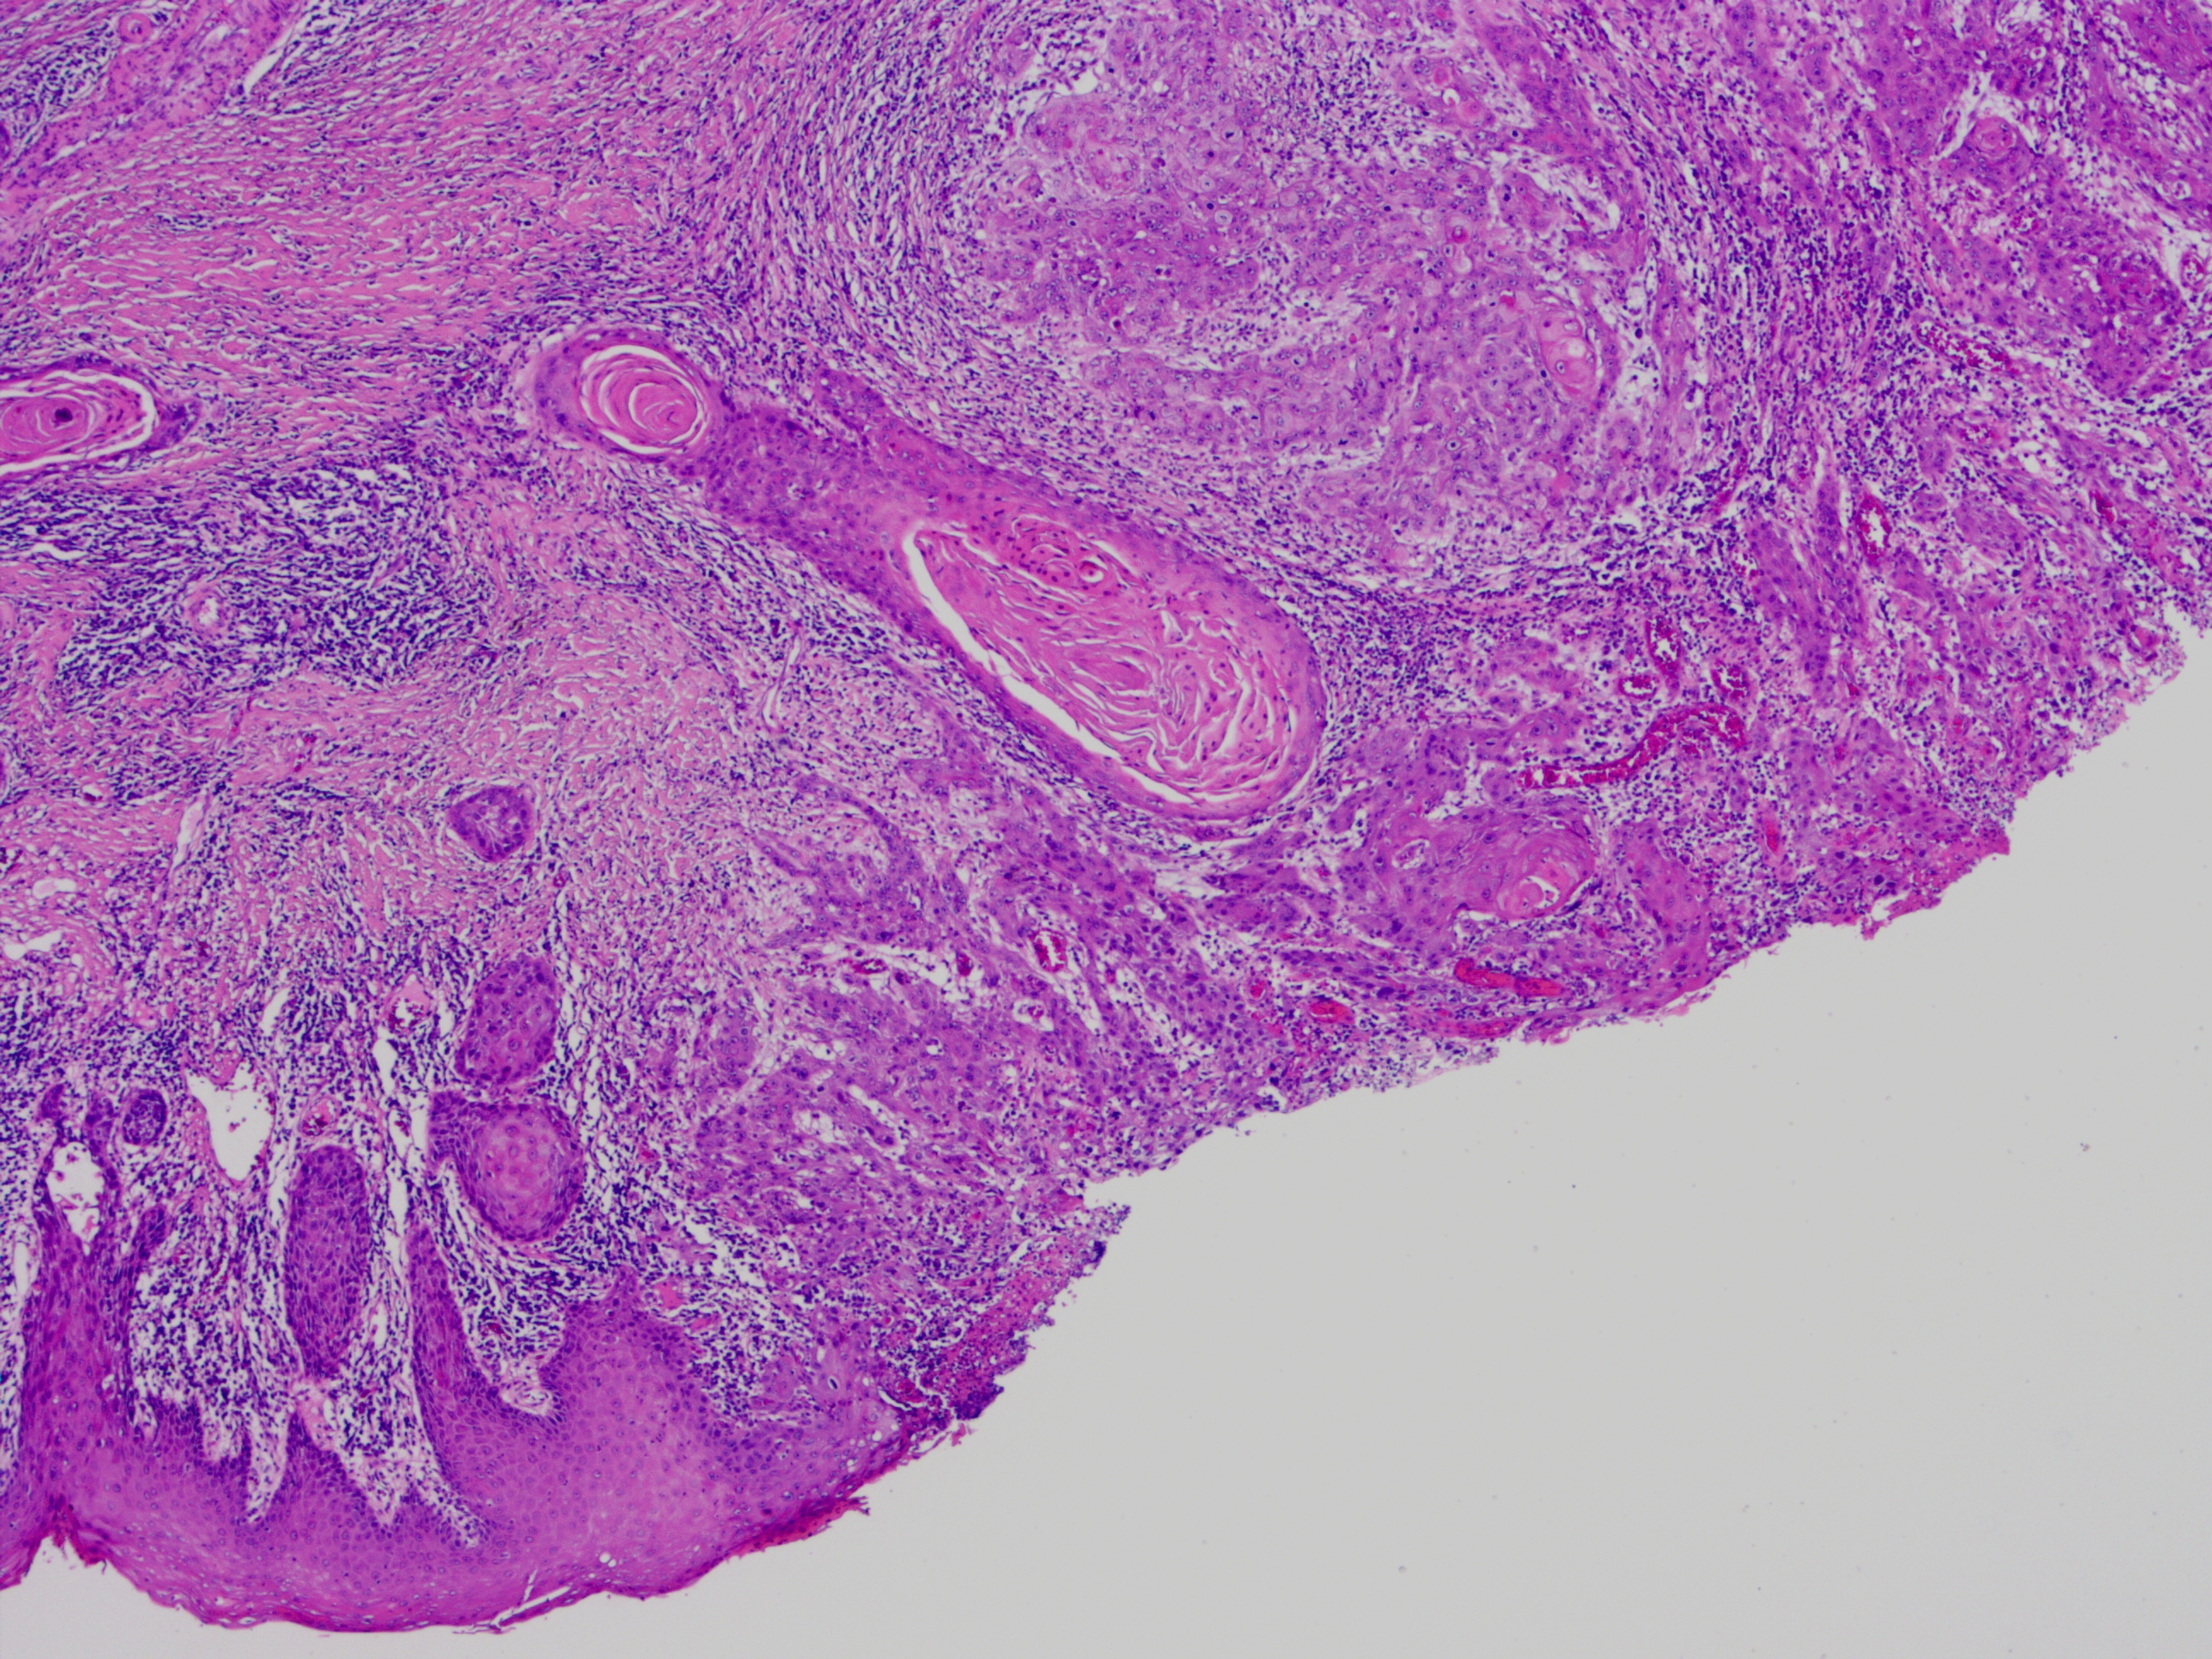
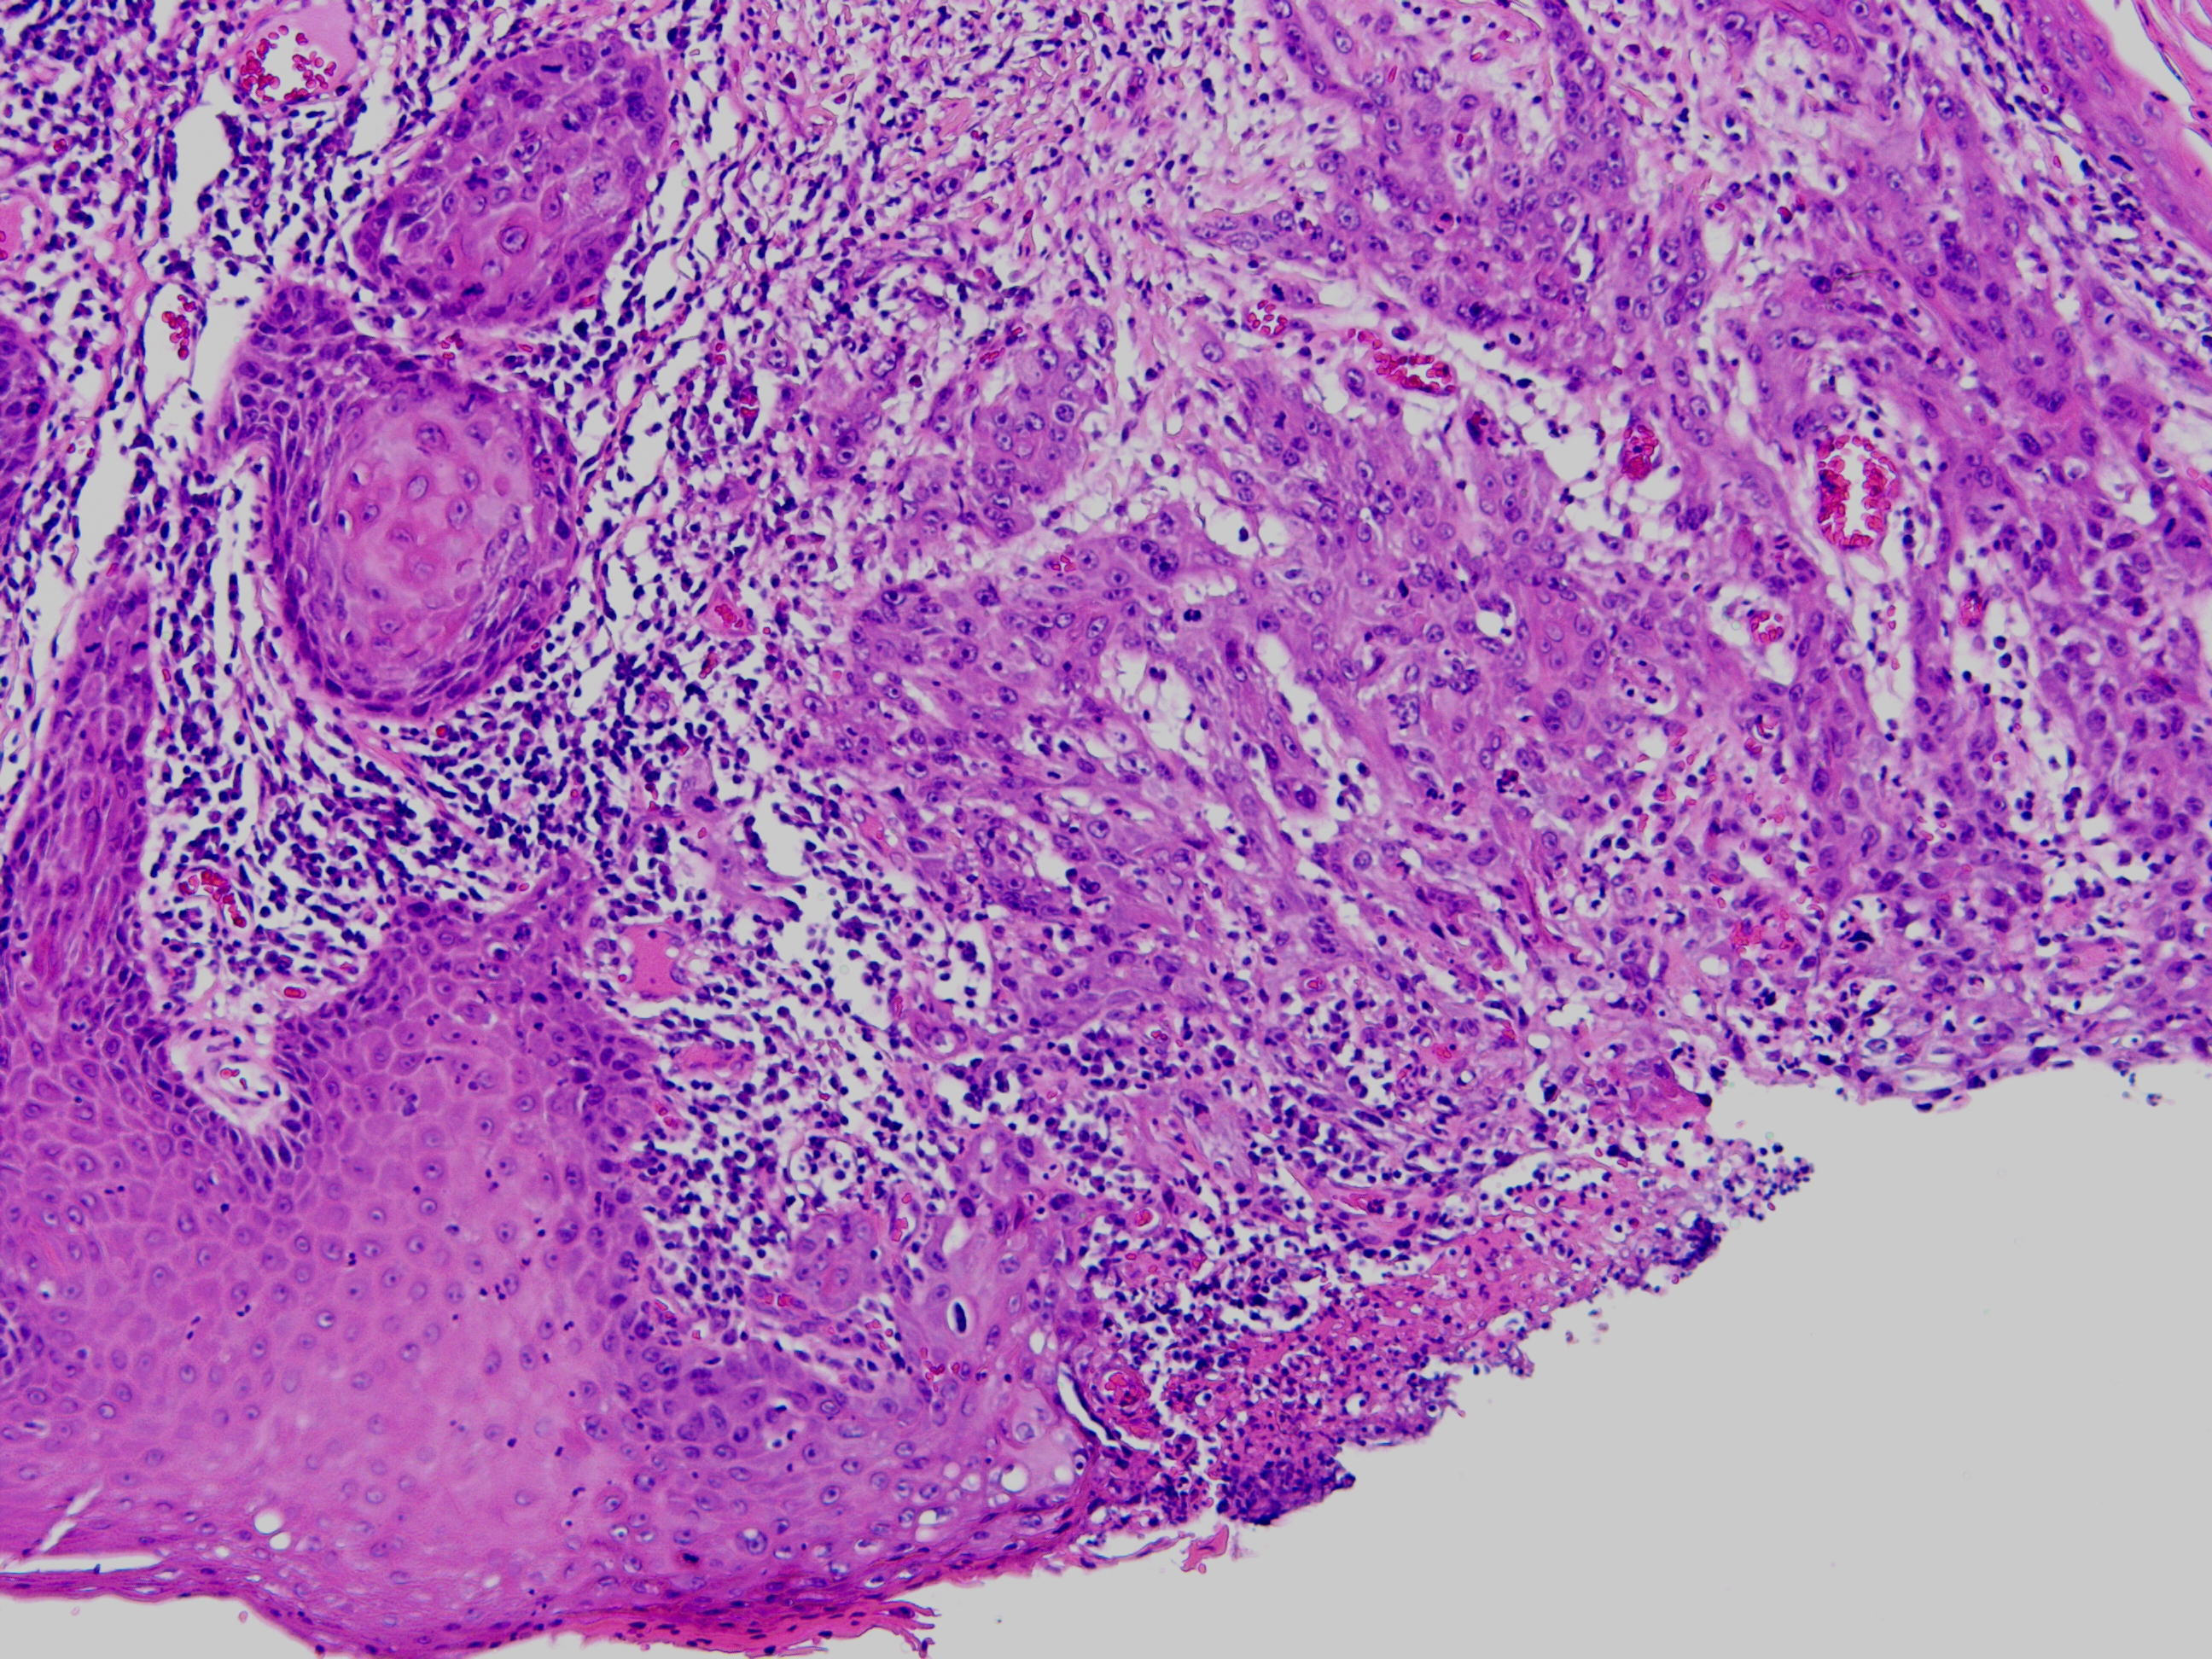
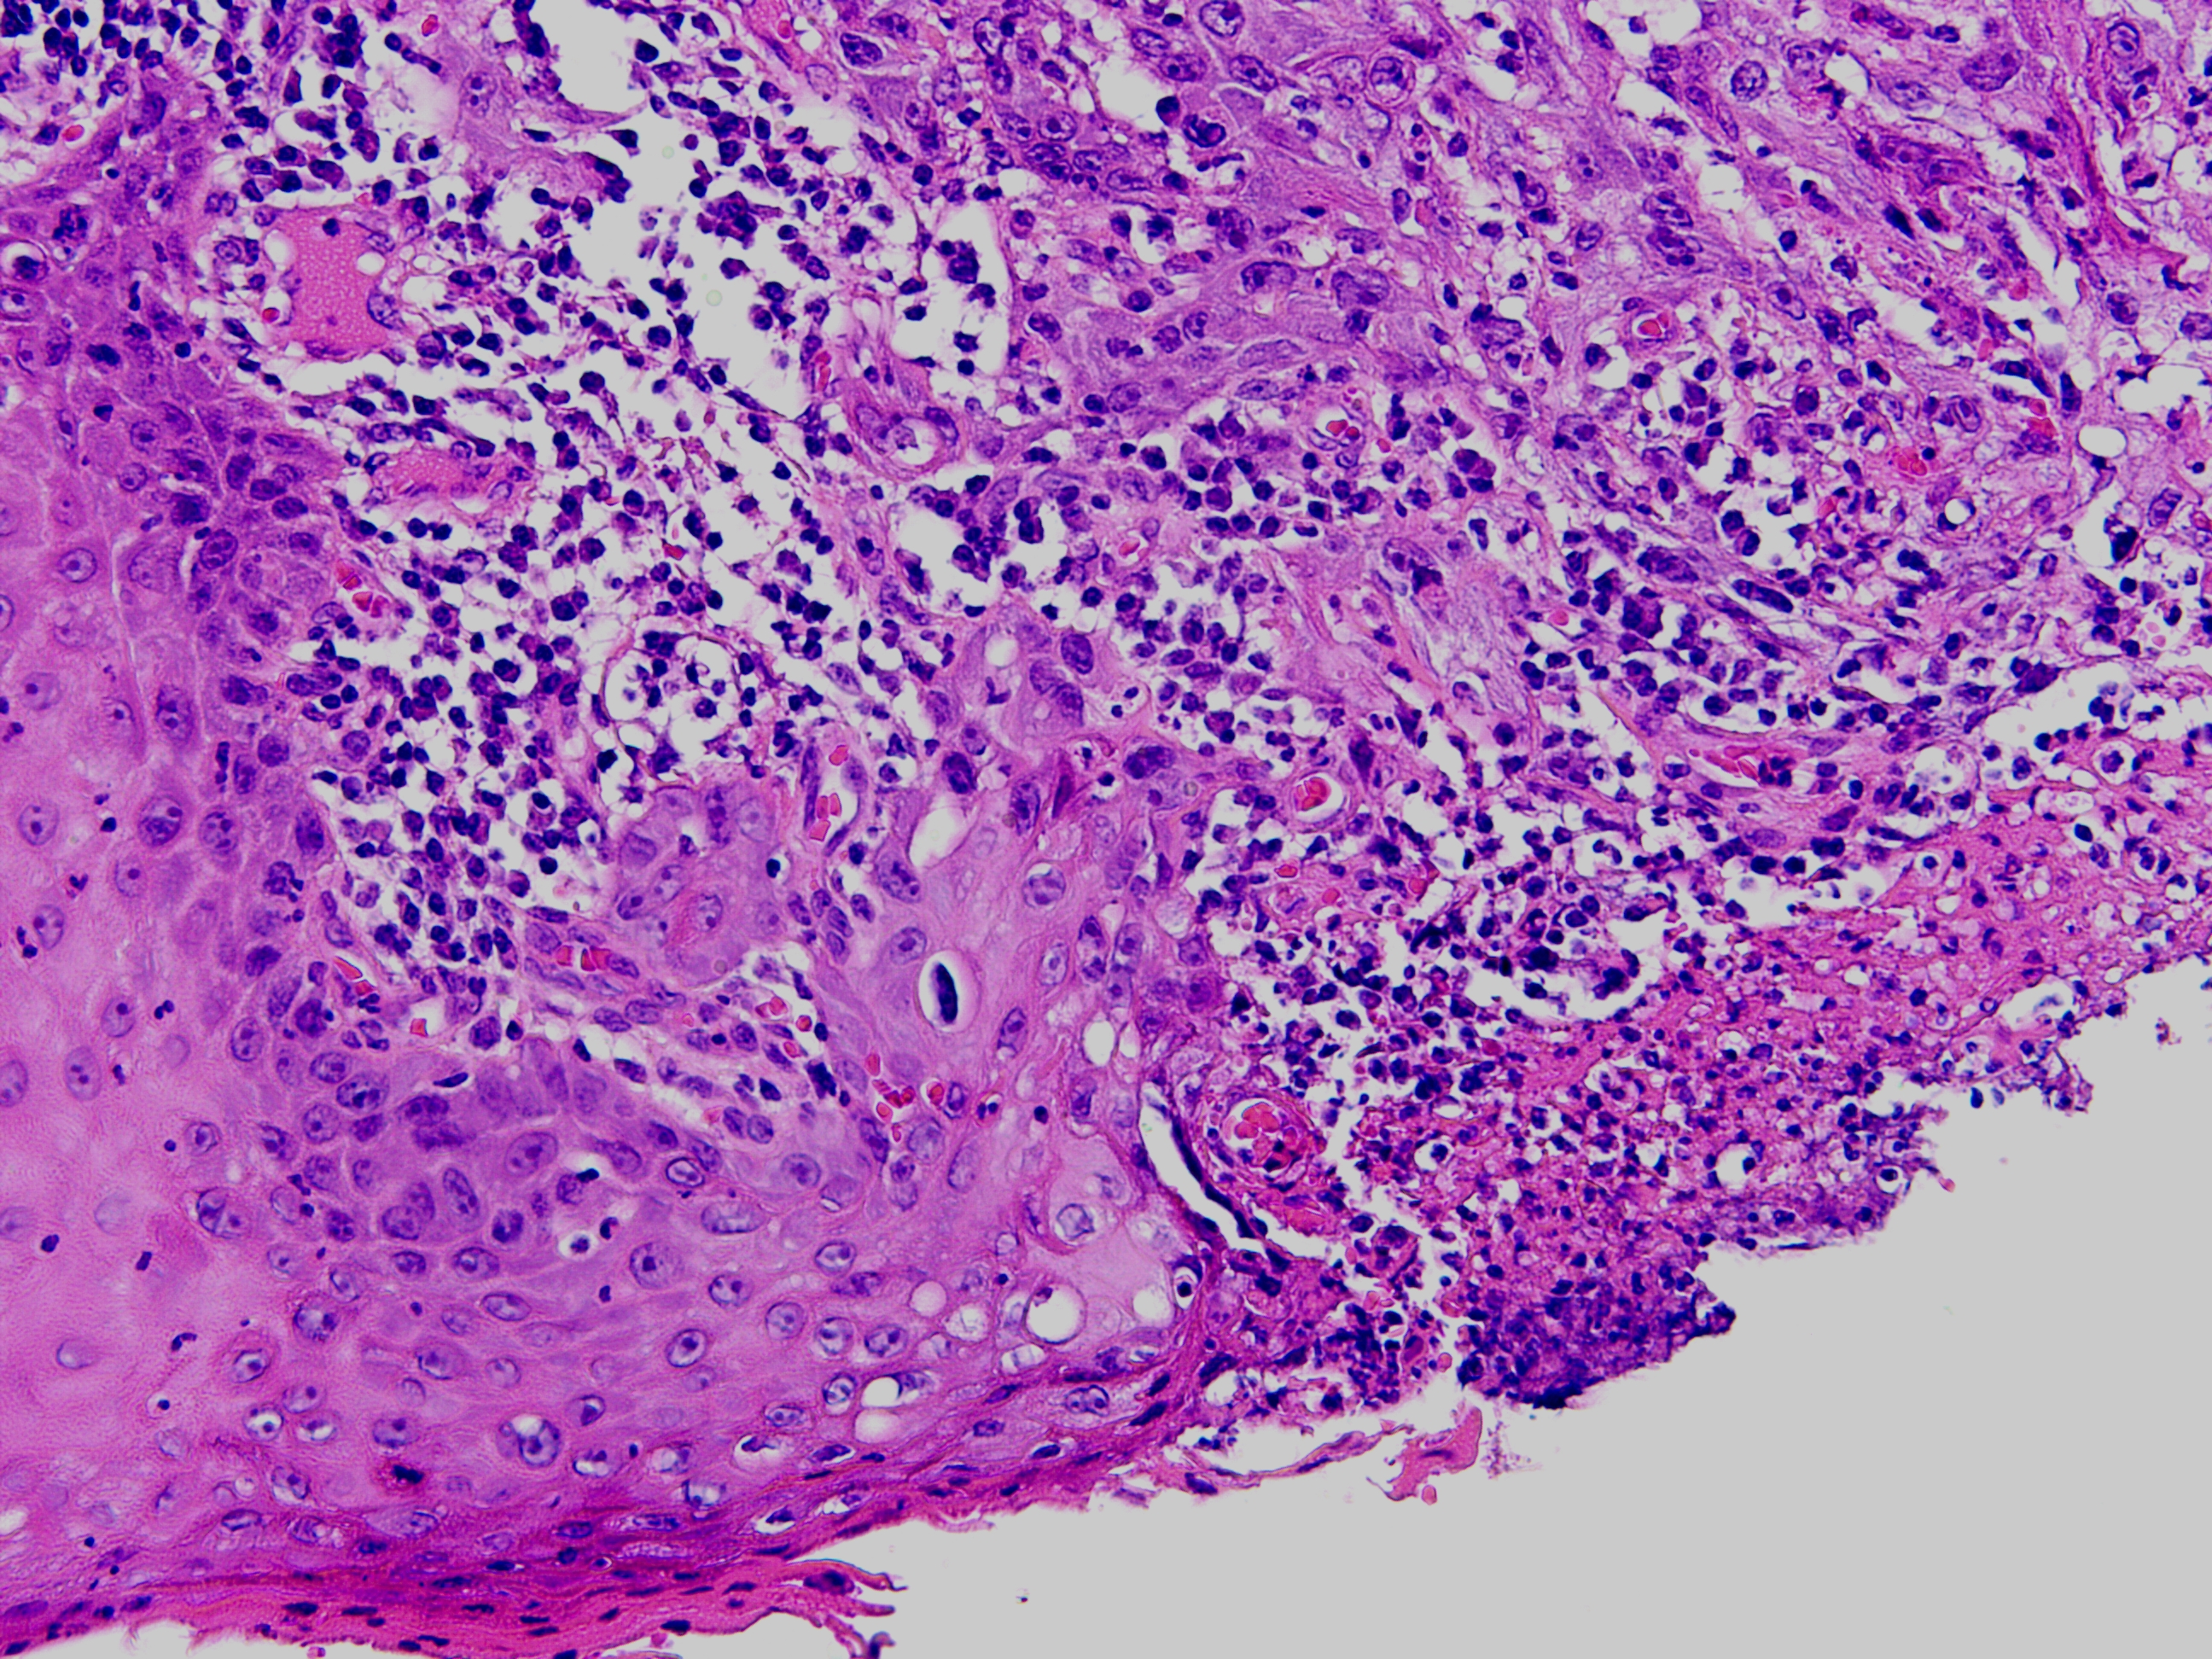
Paraffin section from the gingiva or jaw, H&E: three microscope photos from the tumor using 4x, 10x and 20x objectives, in that order.
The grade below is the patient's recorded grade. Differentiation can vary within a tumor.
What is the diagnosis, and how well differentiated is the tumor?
Moderately differentiated oral squamous cell carcinoma.